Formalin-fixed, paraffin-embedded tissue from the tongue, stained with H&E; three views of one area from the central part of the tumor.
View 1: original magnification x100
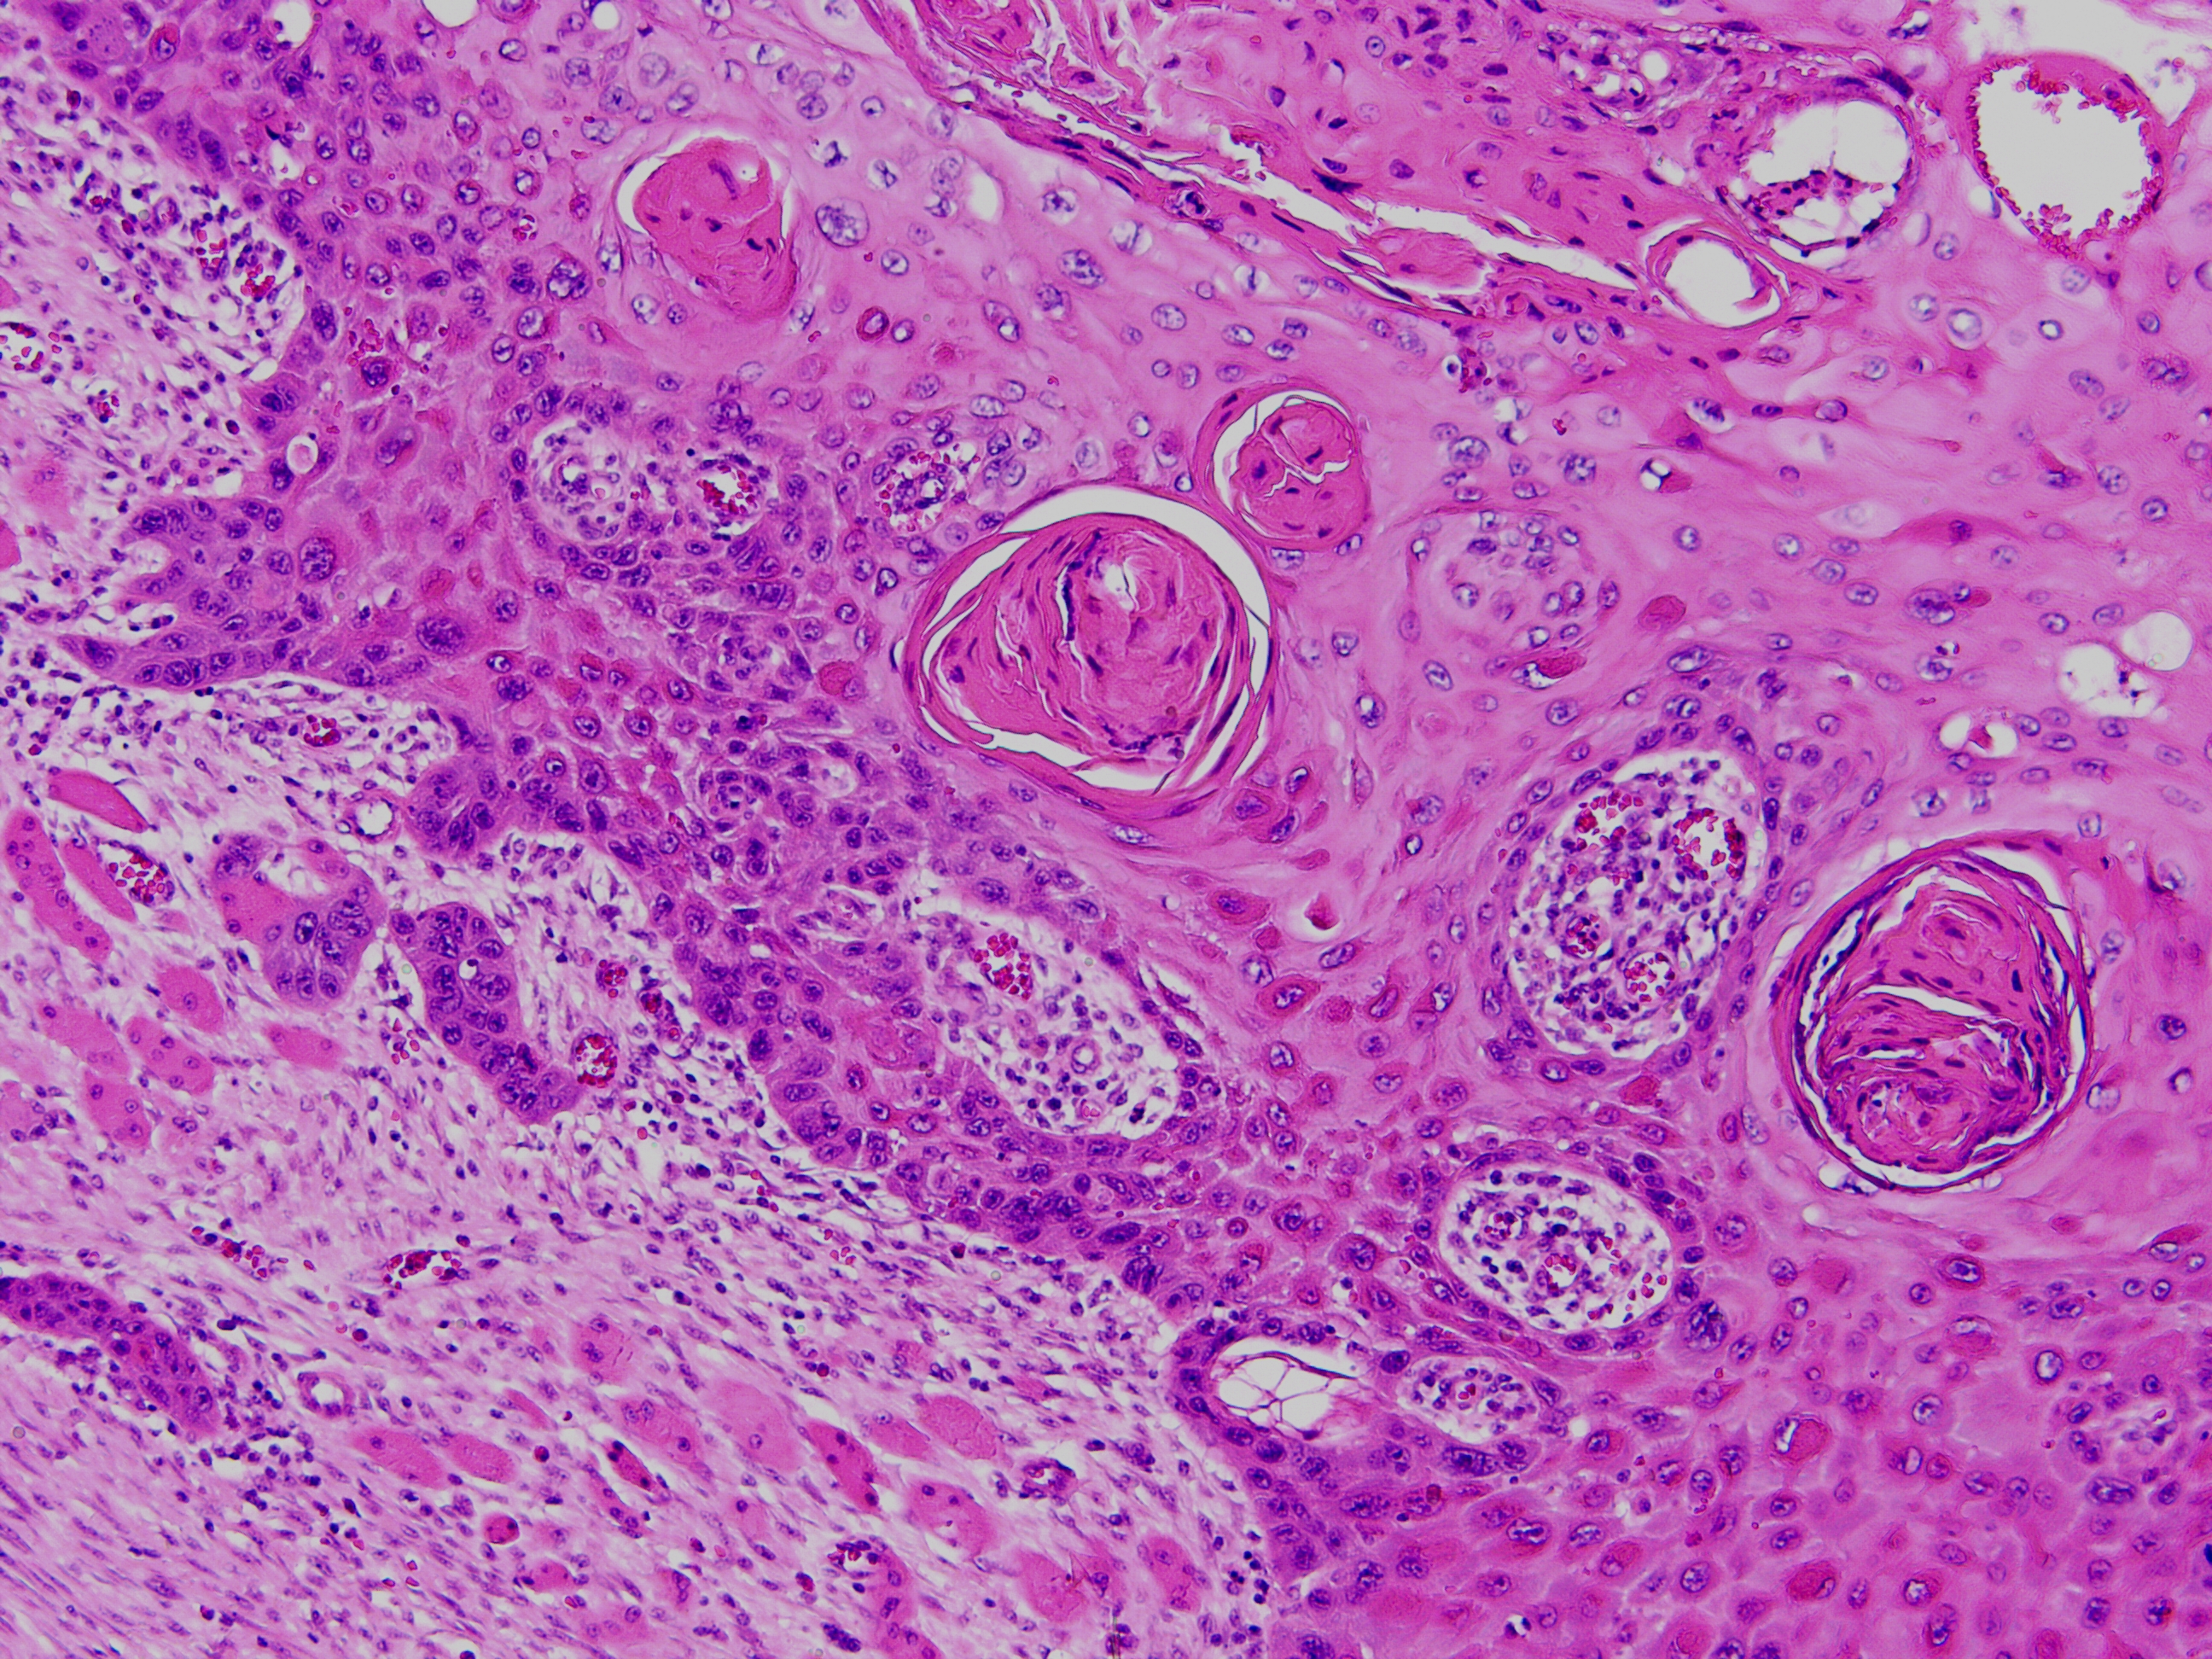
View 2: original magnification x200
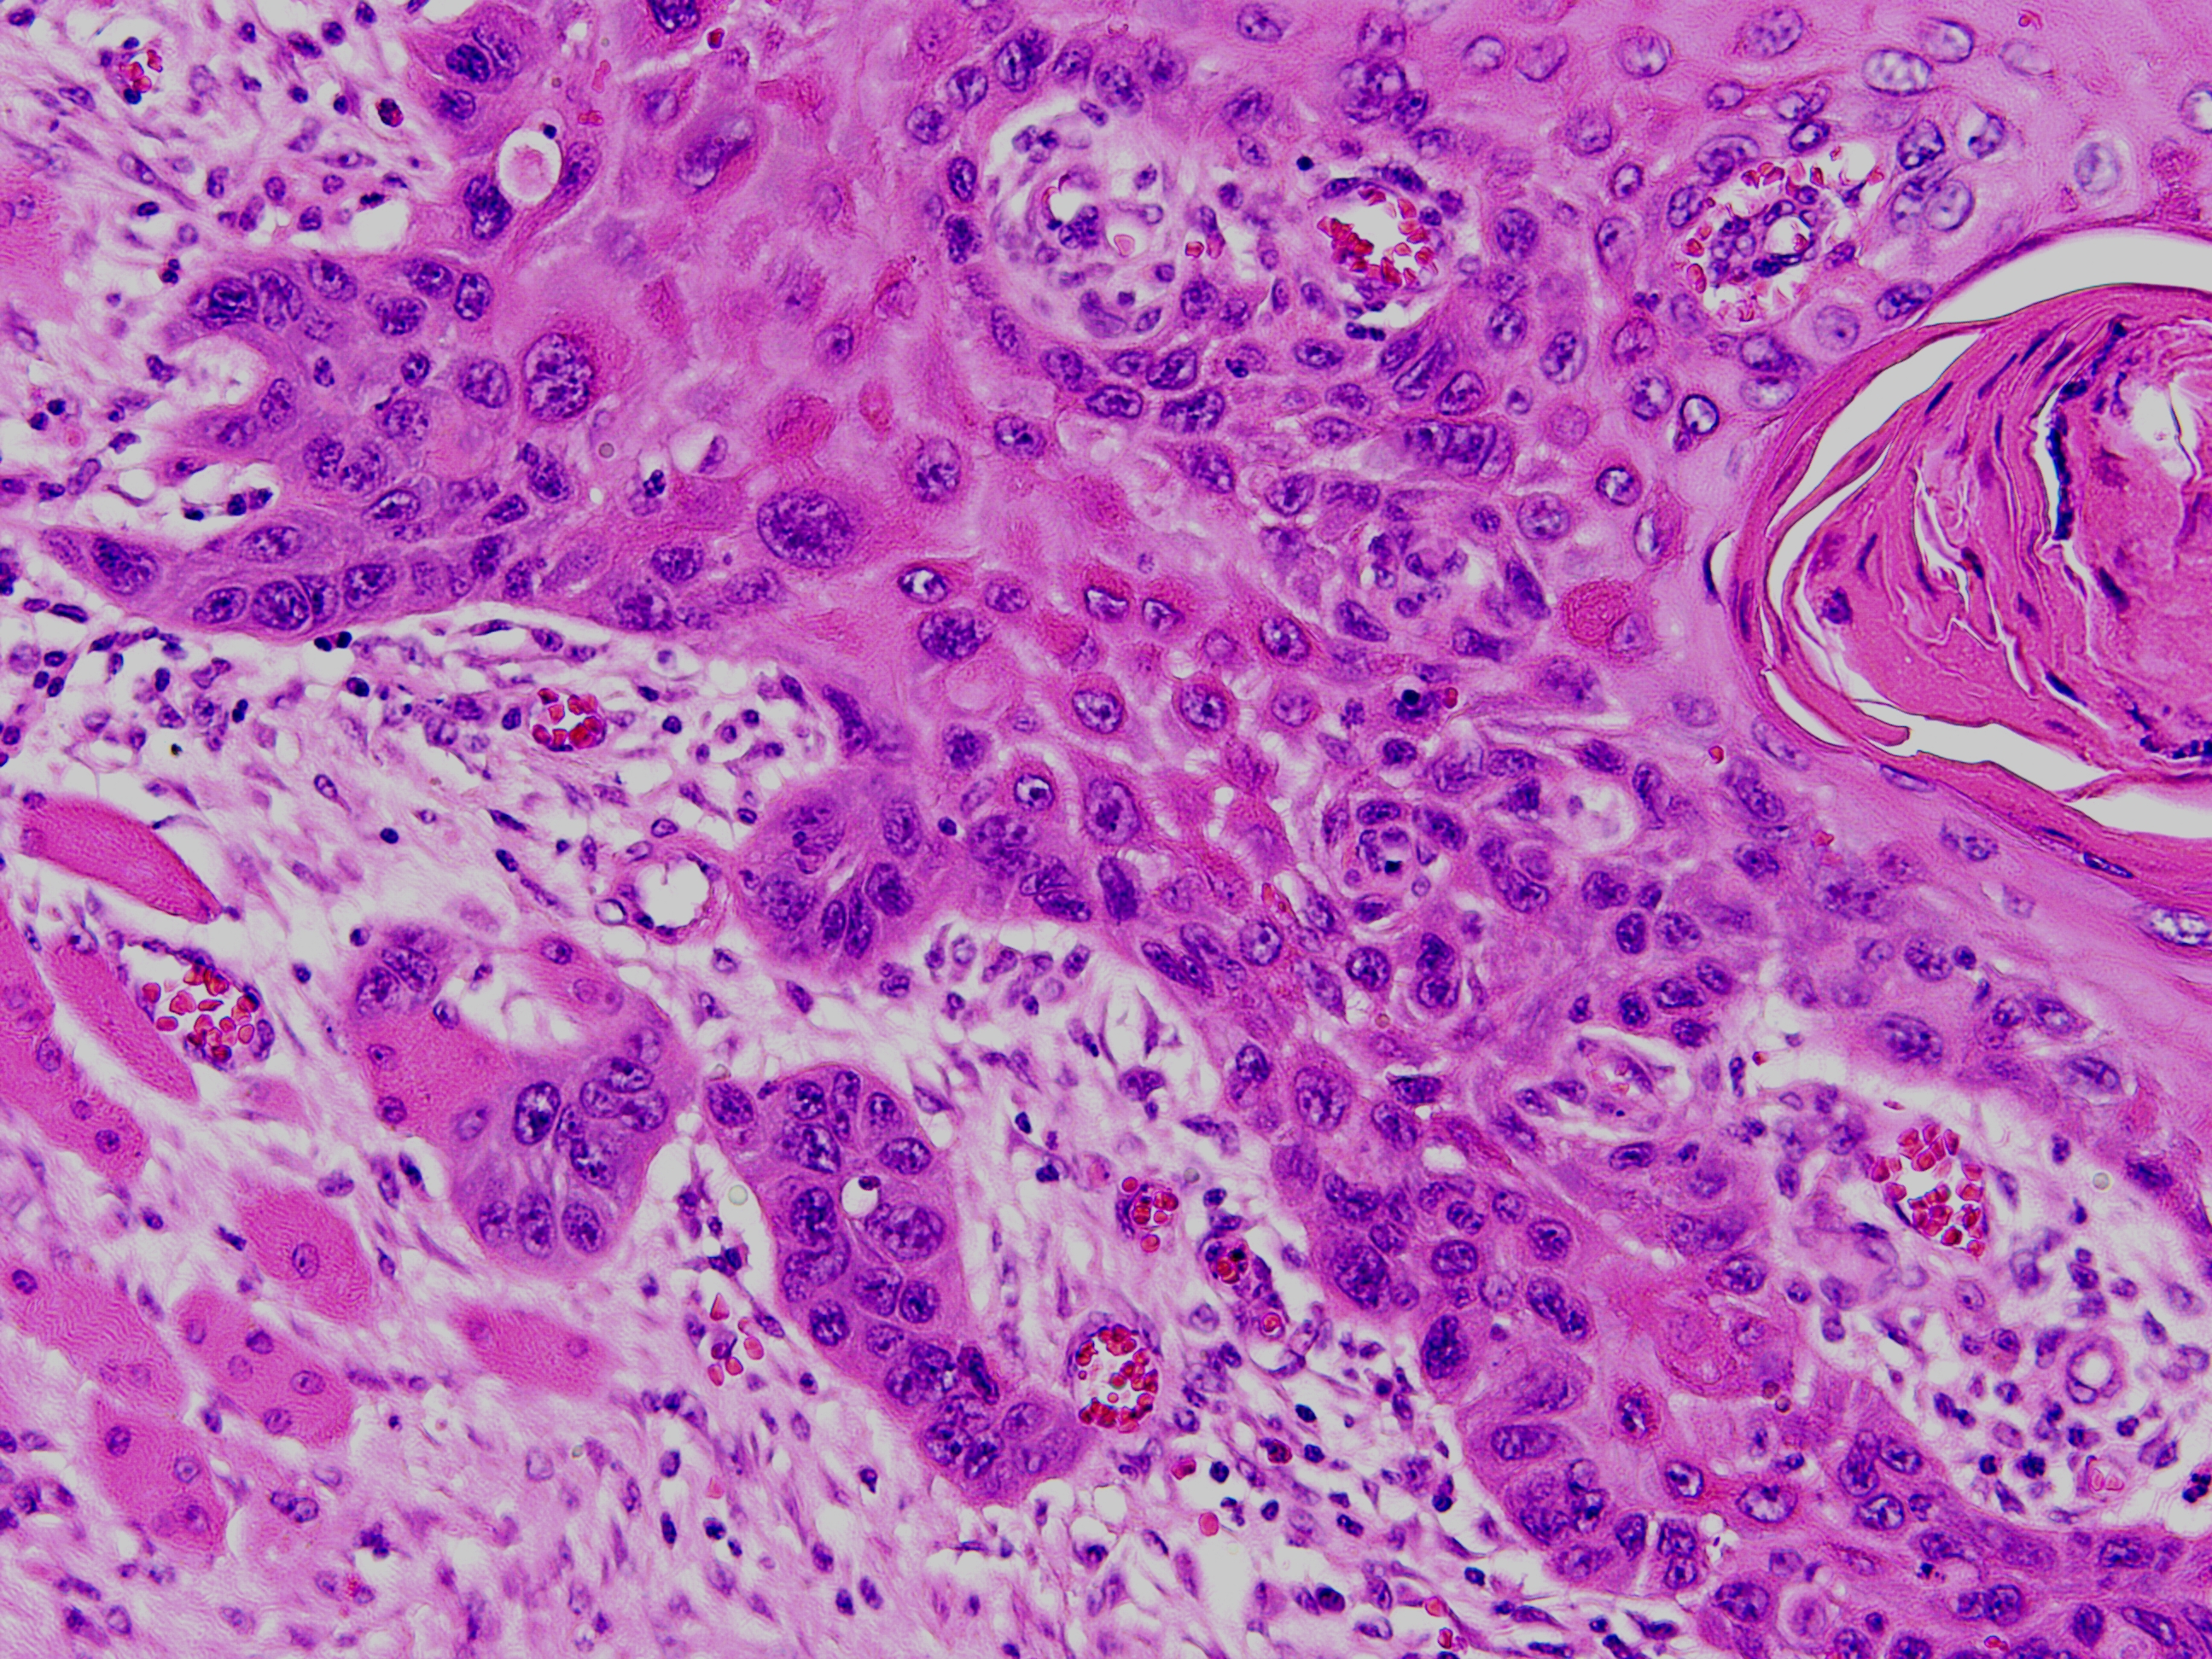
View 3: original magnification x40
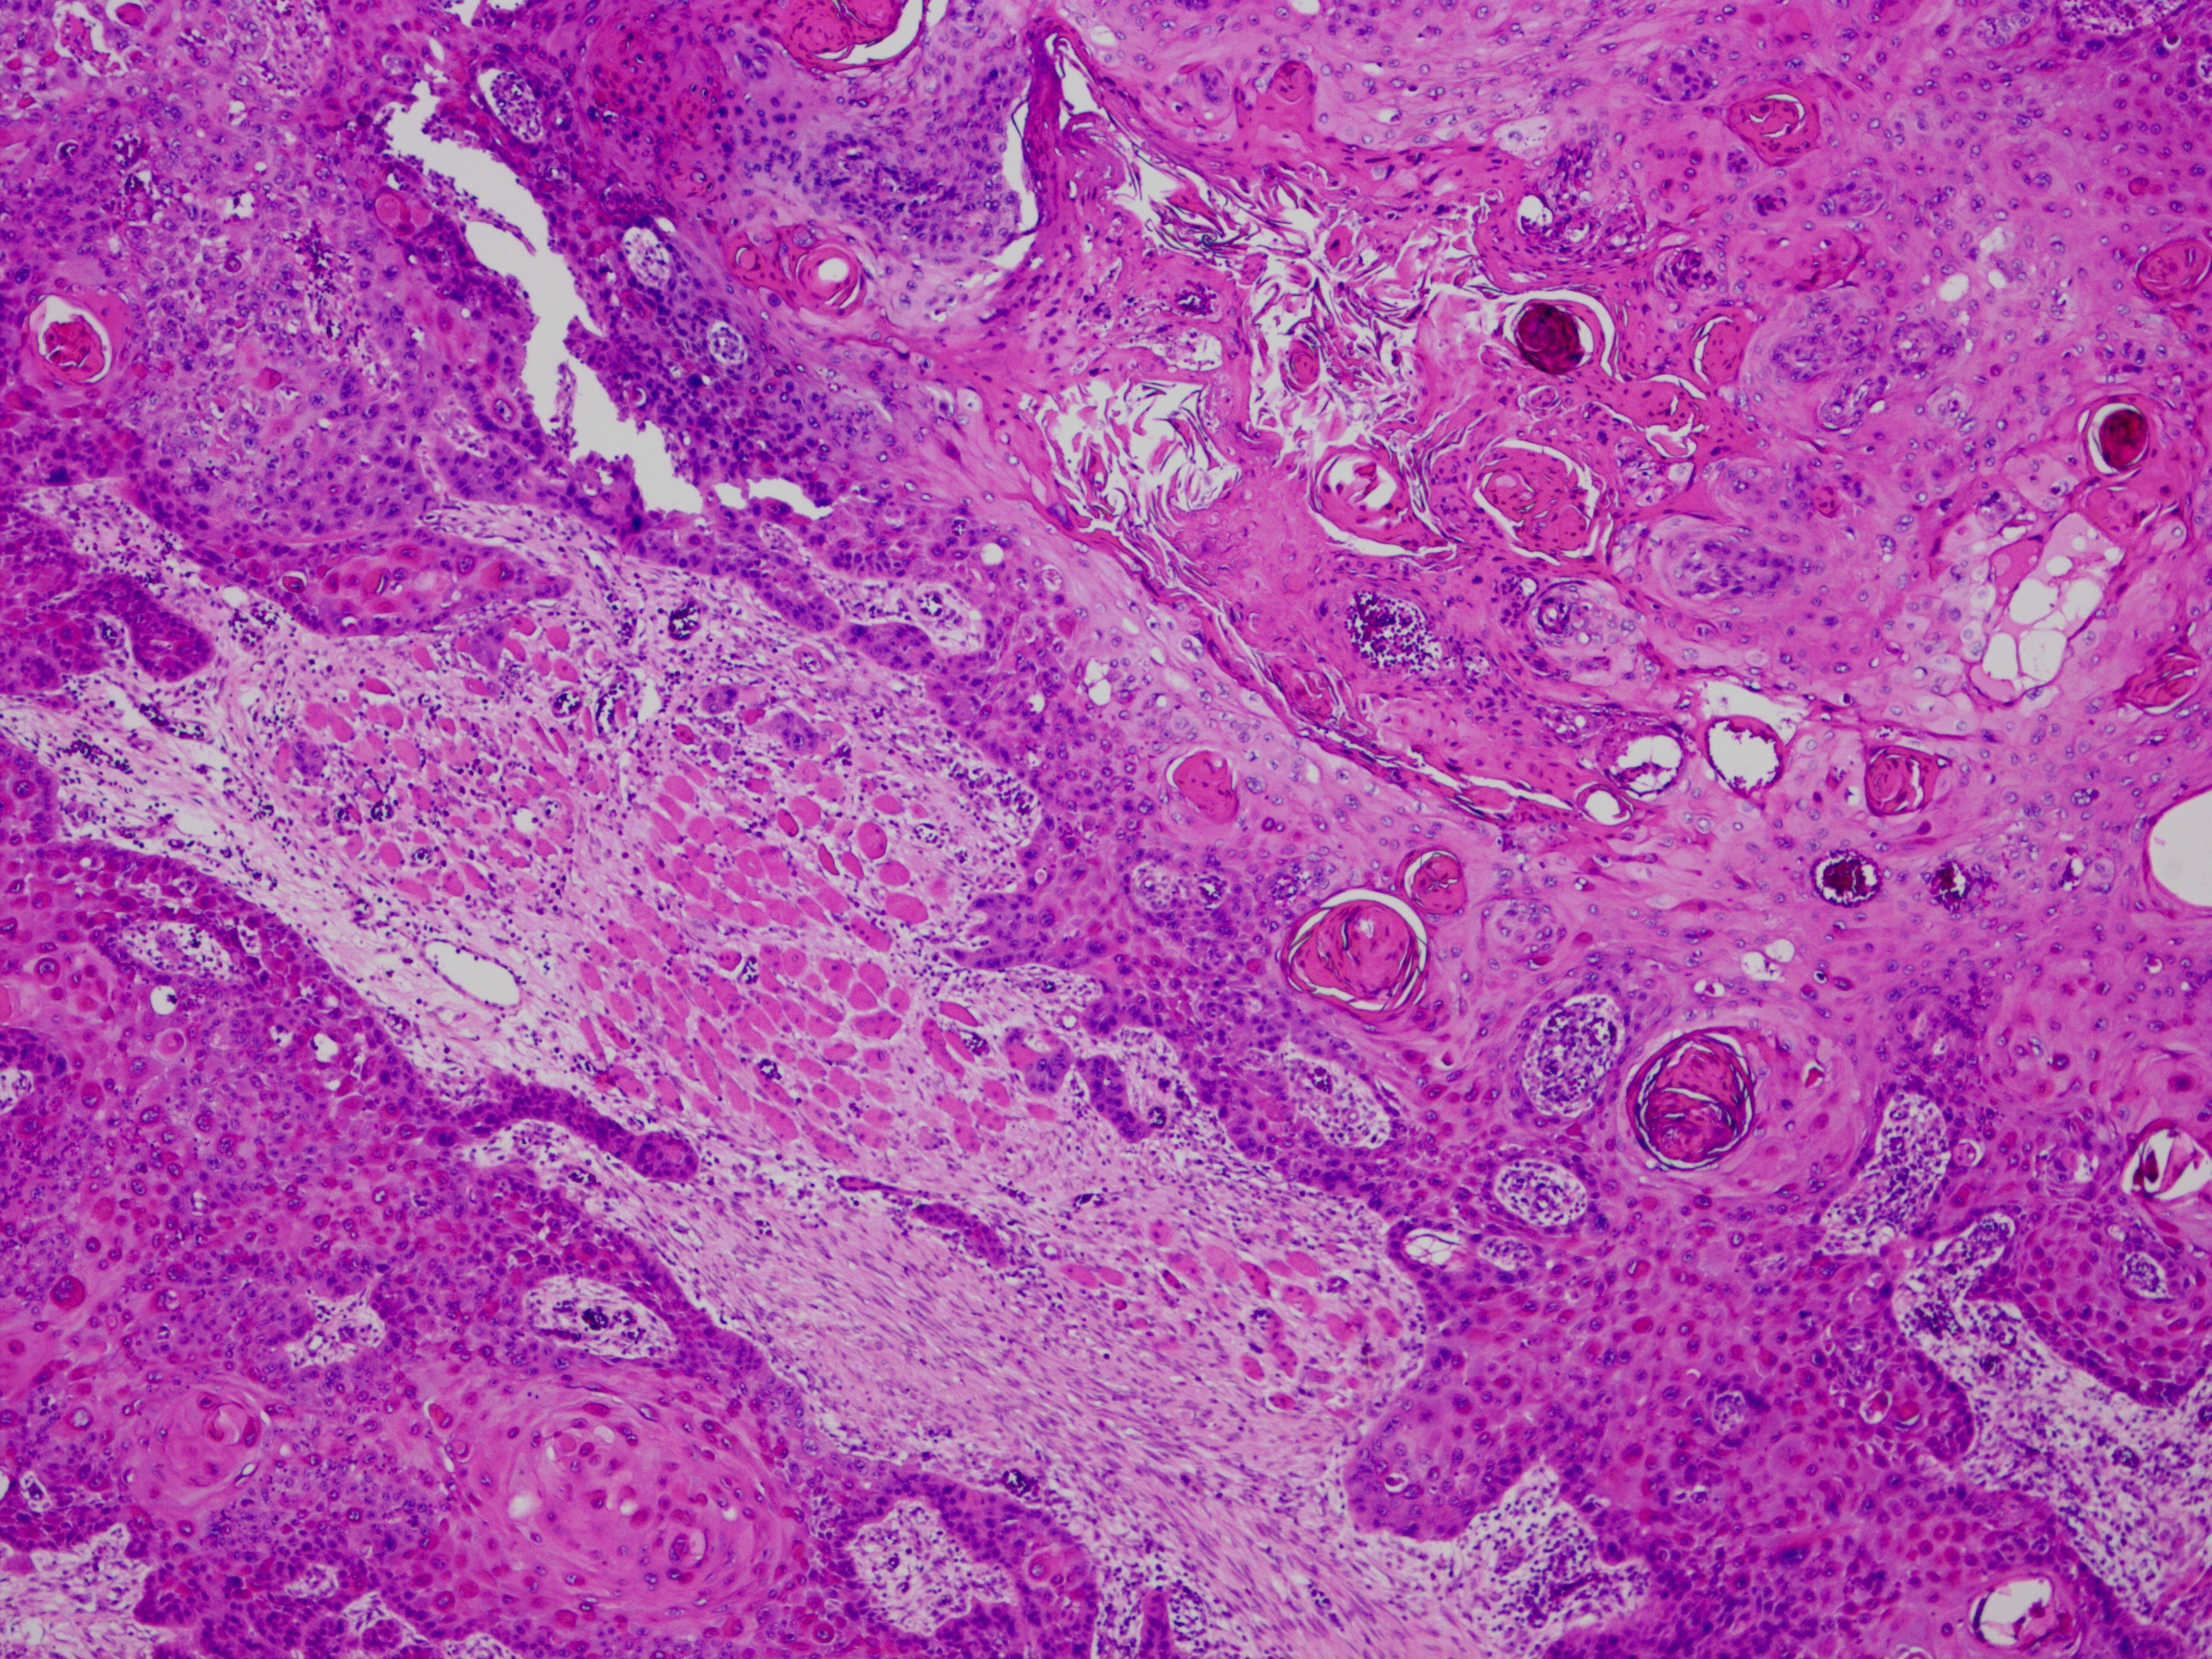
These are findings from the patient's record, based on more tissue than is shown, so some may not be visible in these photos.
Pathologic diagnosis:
Oral squamous cell carcinoma, well differentiated.
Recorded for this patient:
There is no record of intravascular tumor emboli, perineural invasion or regional lymph node metastasis. The record gives the surgical margin as clear of tumor.